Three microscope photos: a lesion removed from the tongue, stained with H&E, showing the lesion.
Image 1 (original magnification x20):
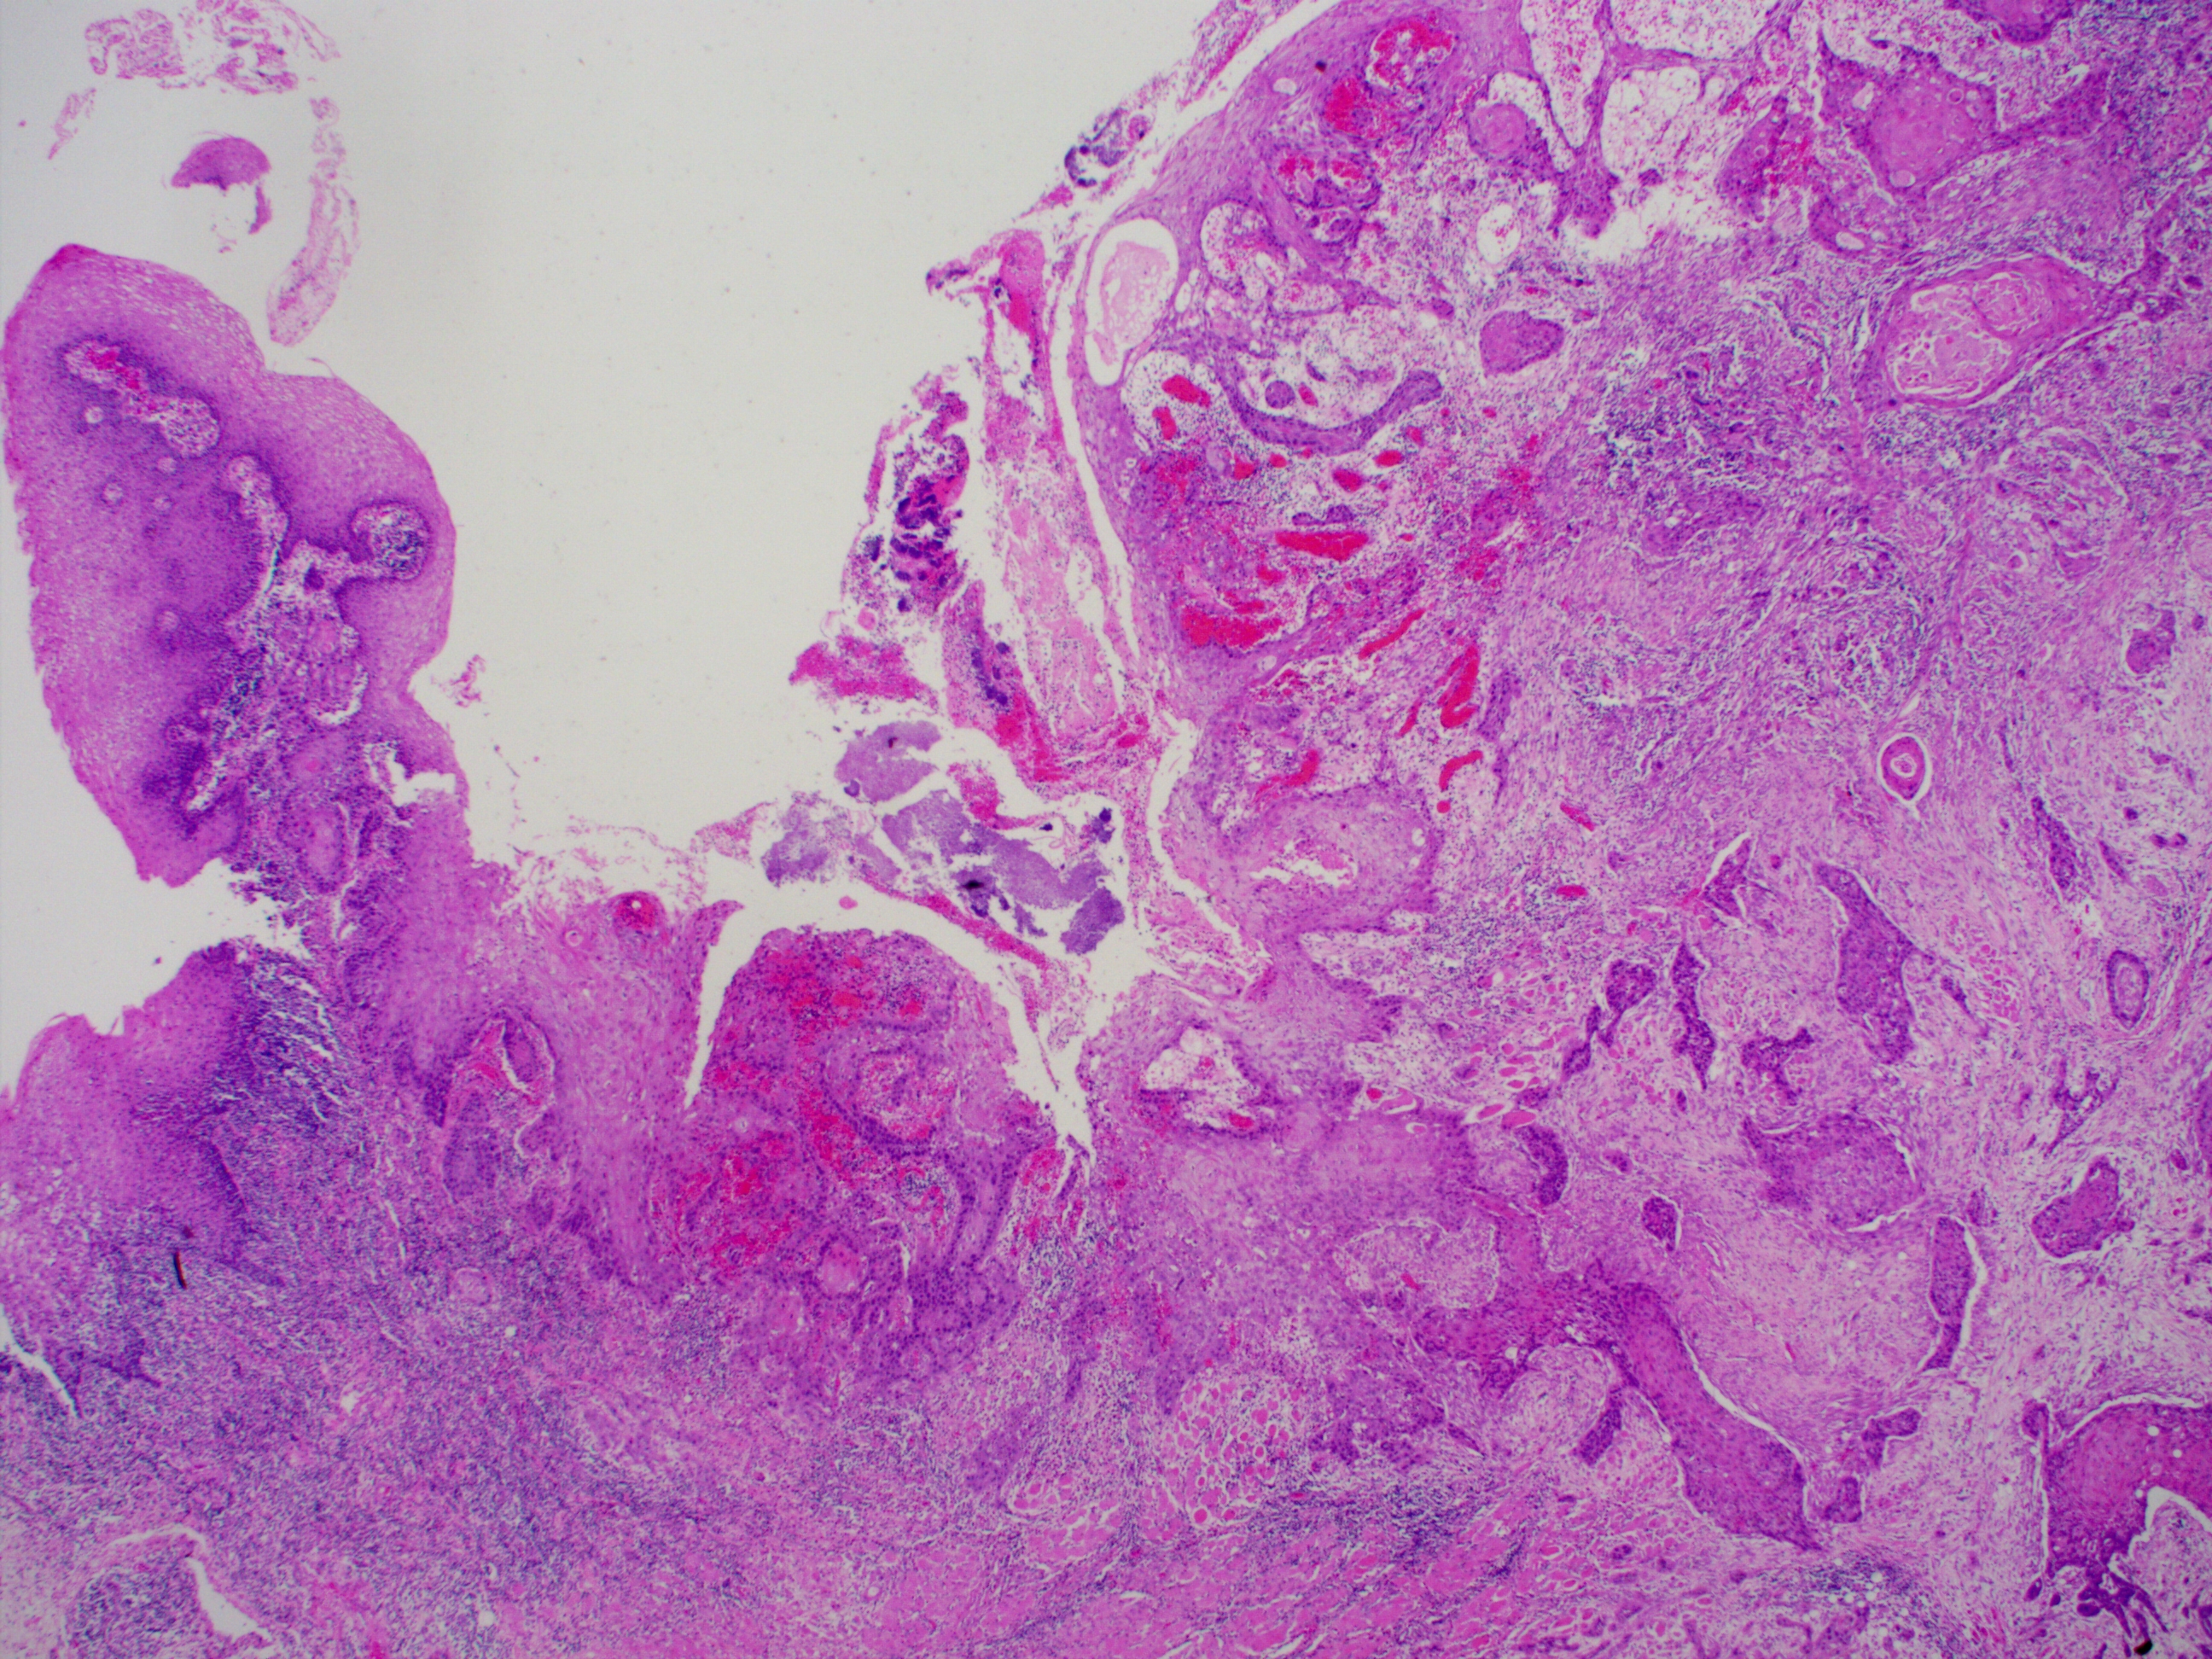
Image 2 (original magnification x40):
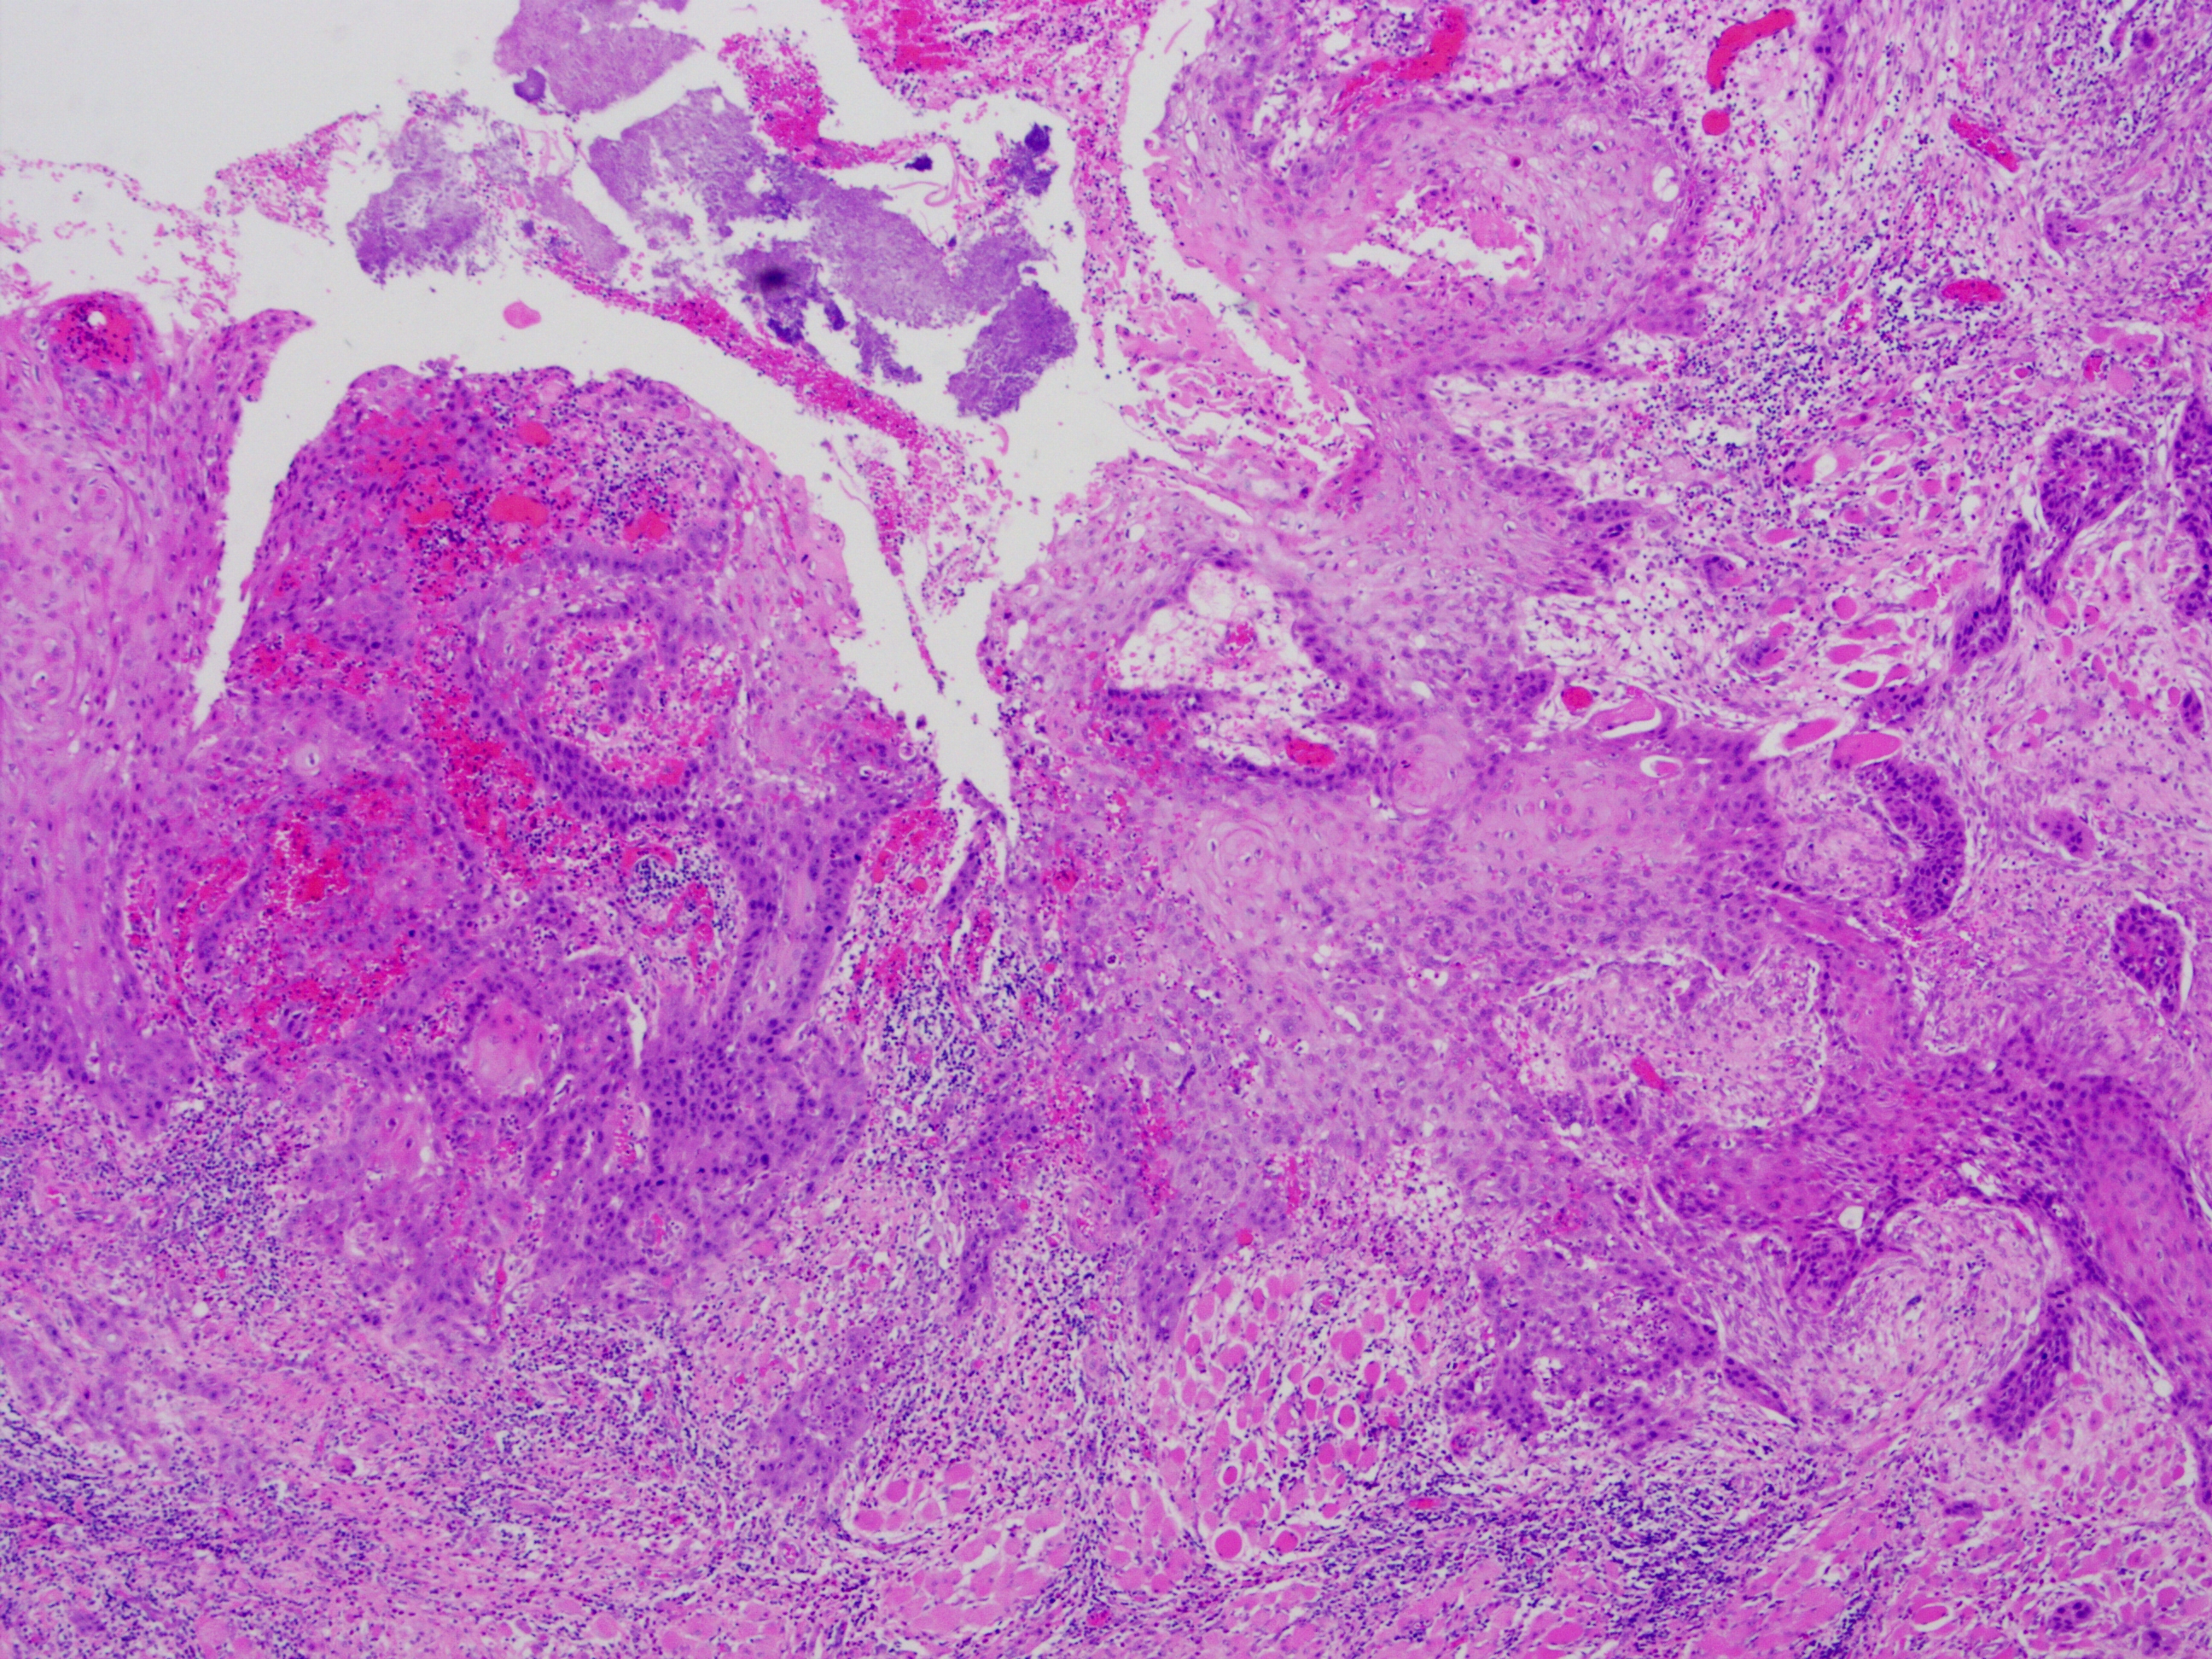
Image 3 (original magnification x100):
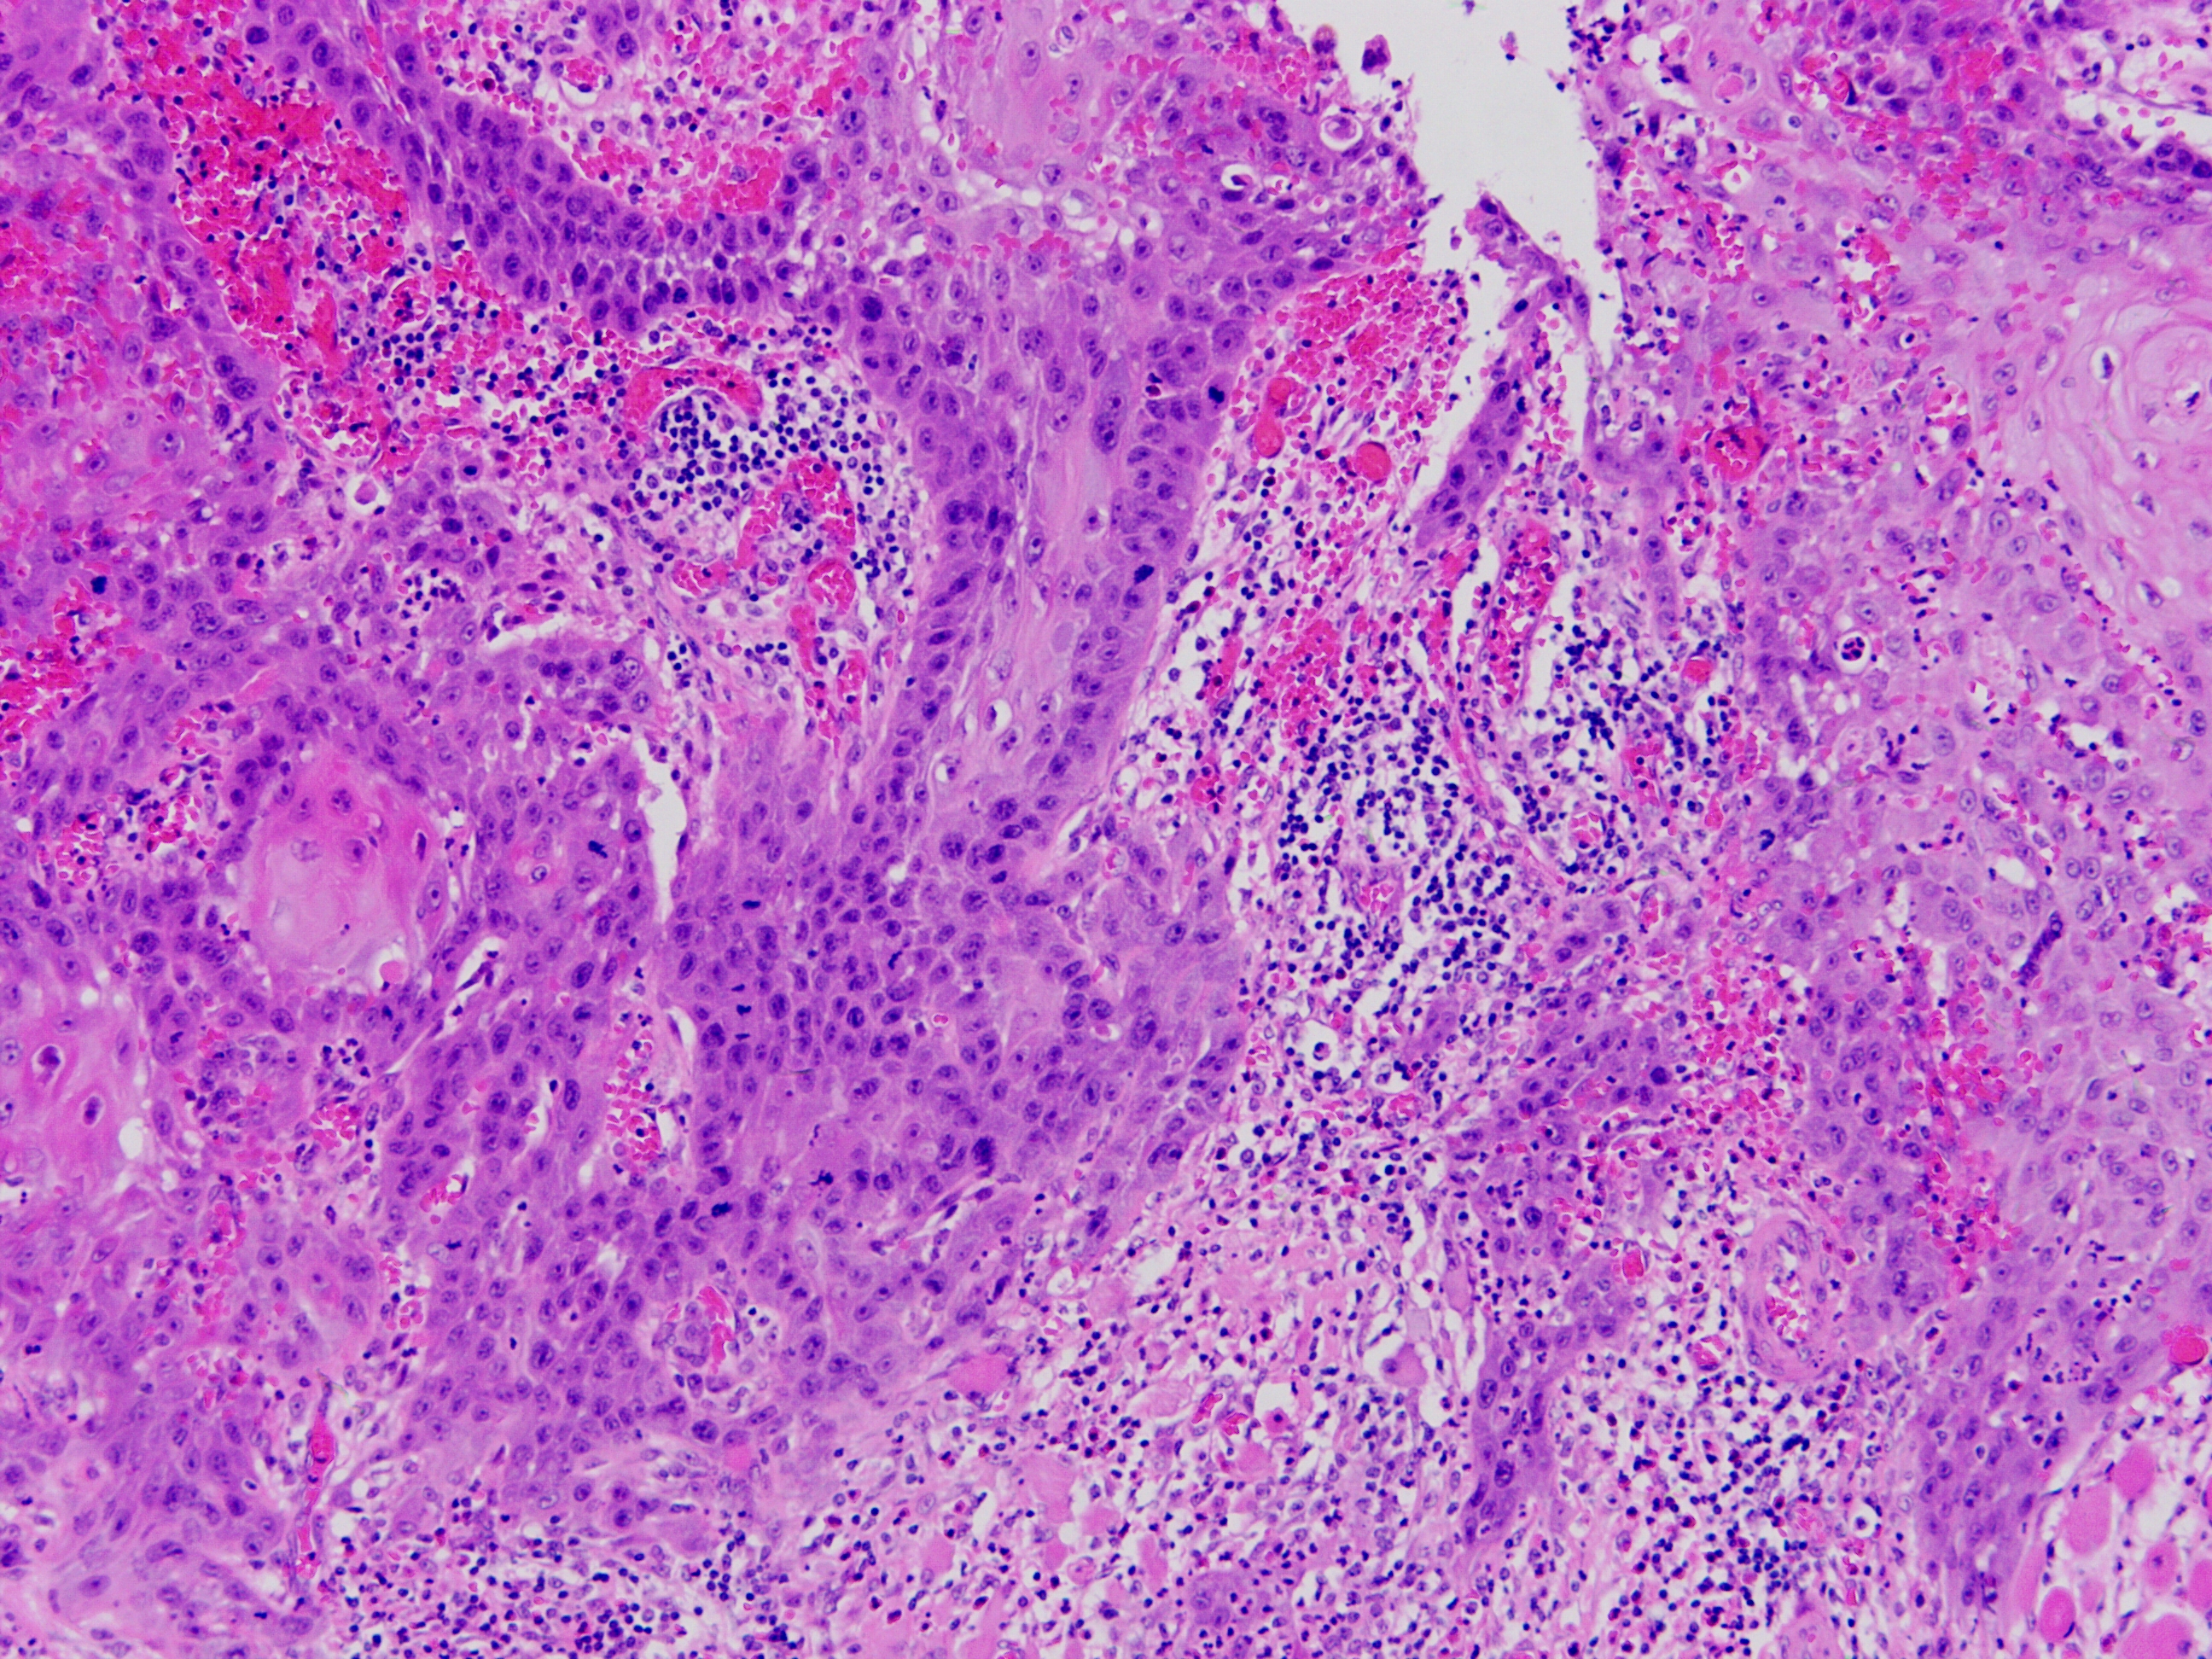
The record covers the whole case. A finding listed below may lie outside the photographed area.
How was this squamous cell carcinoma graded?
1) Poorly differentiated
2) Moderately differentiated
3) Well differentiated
Answer: 3) Well differentiated.
Recorded findings include perineural invasion. The record shows no intravascular tumor emboli or regional lymph node metastasis. The resection margin was recorded as negative.